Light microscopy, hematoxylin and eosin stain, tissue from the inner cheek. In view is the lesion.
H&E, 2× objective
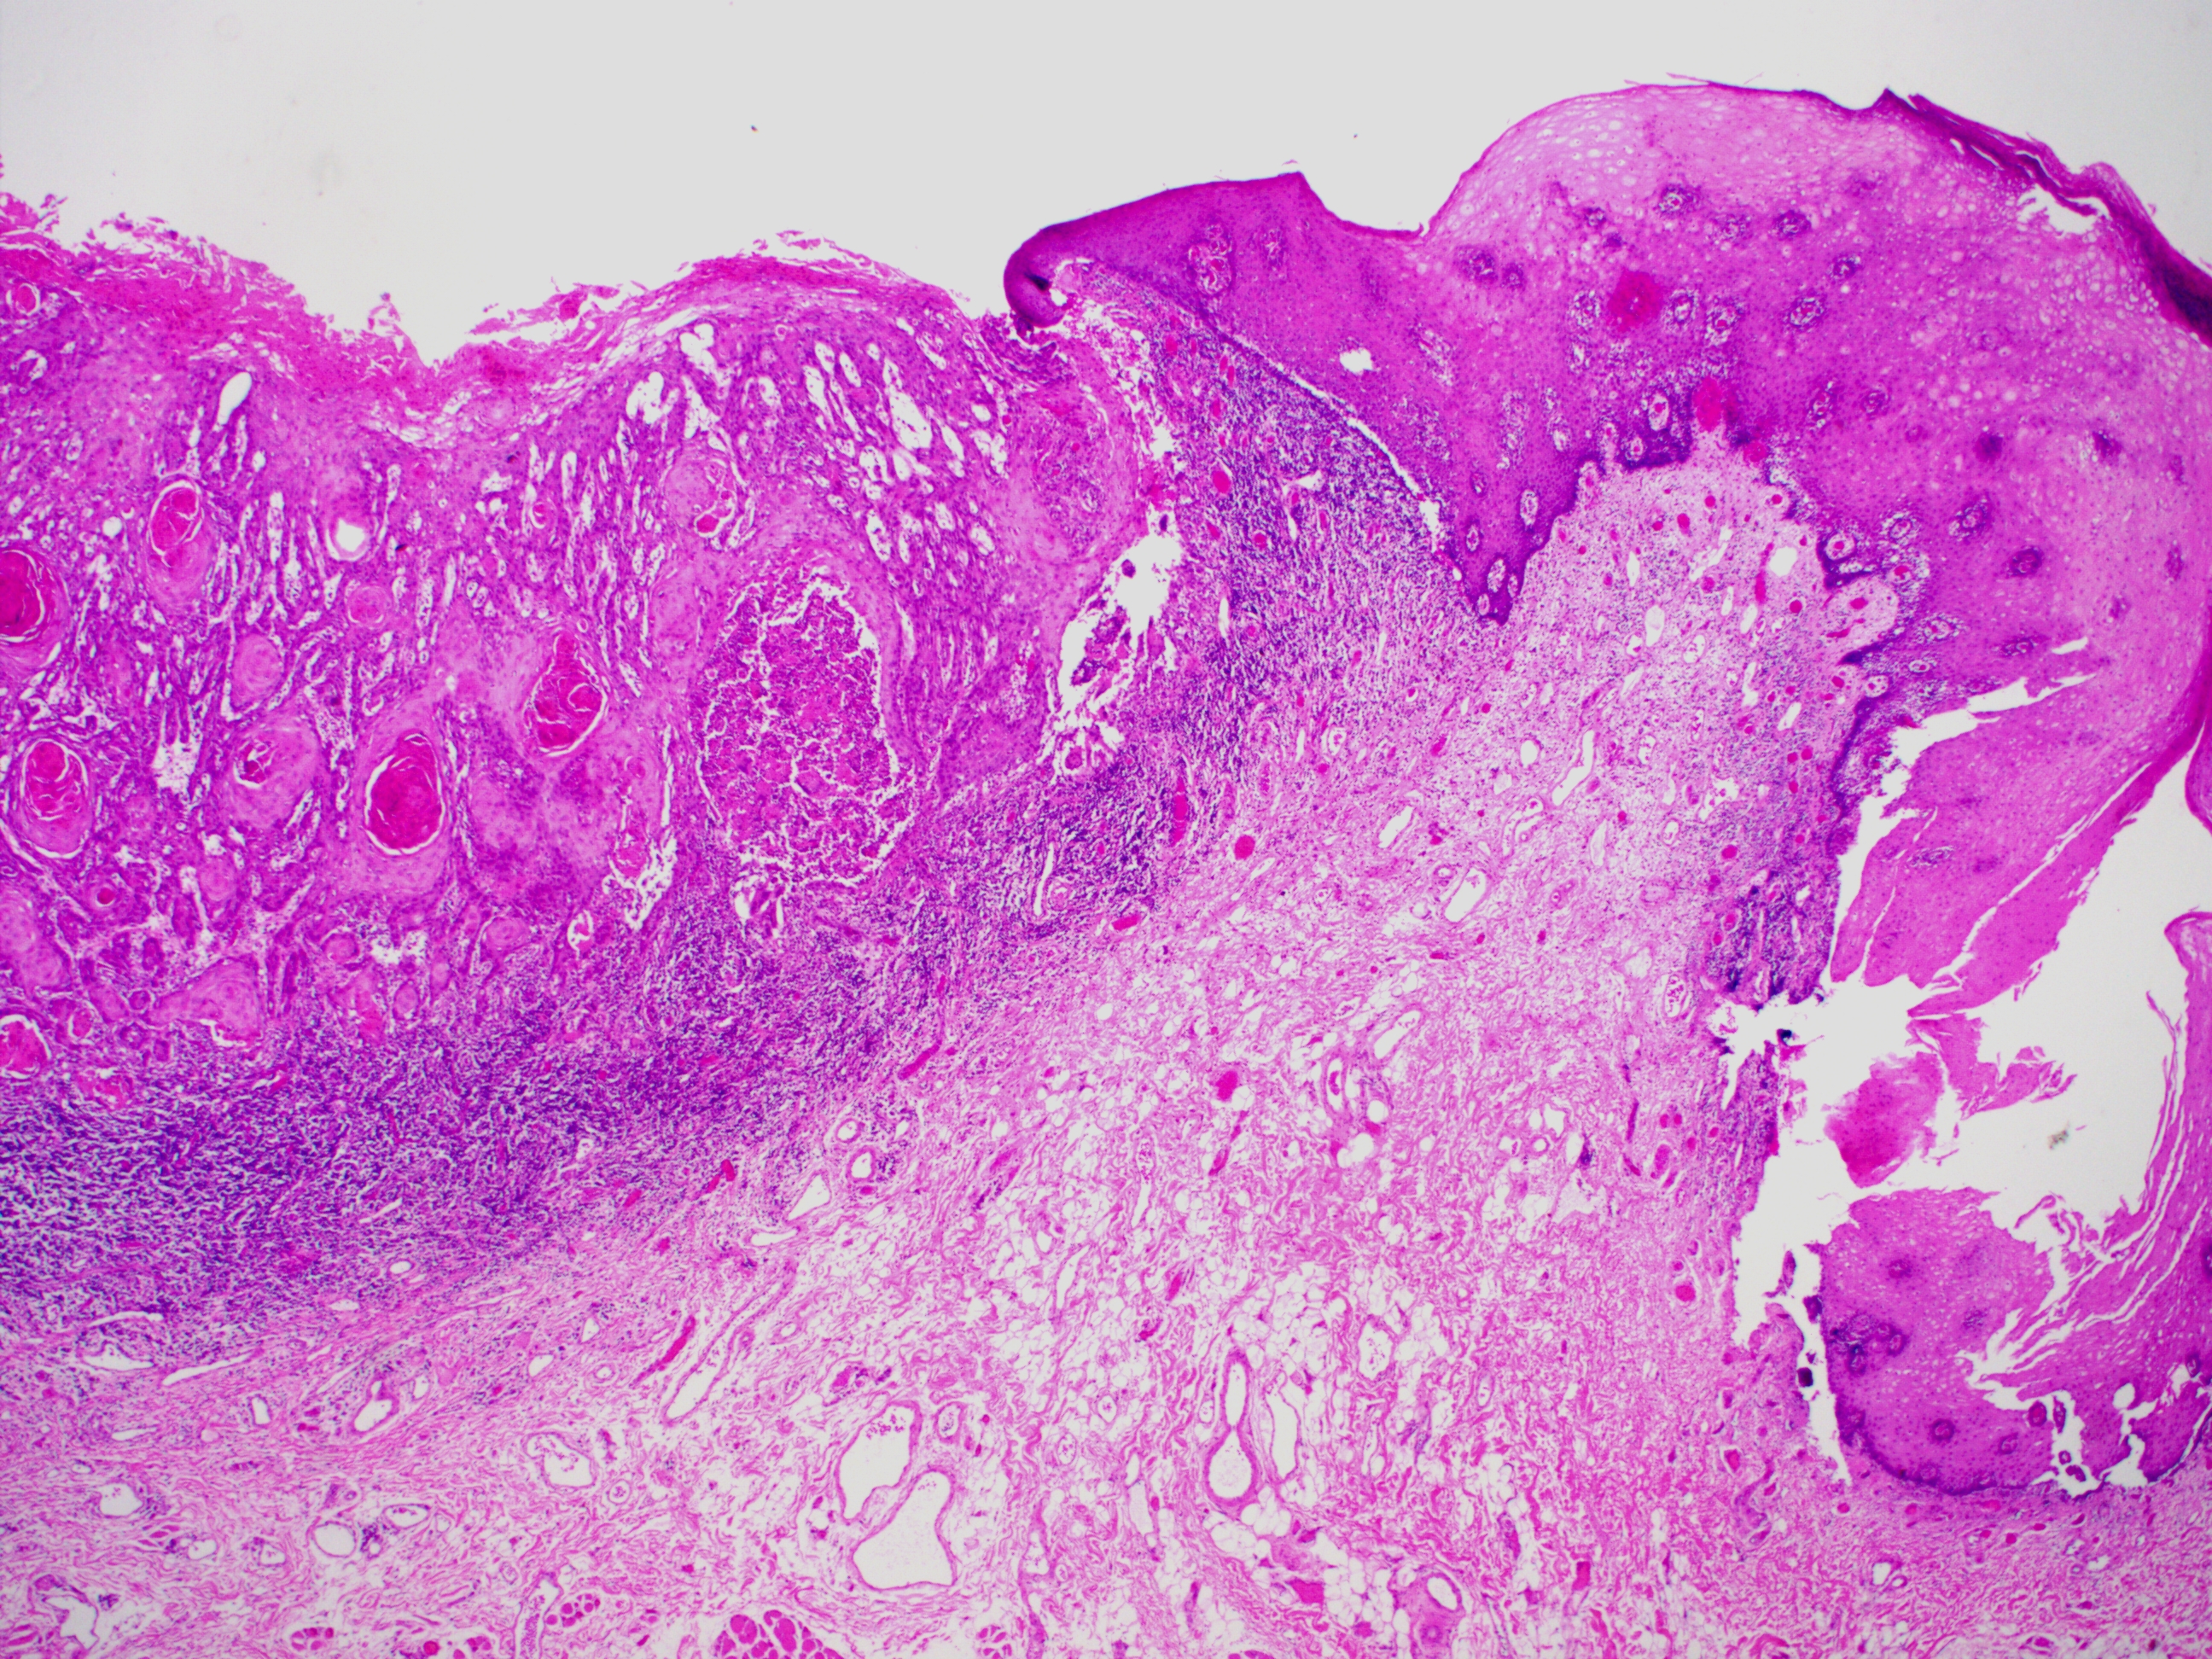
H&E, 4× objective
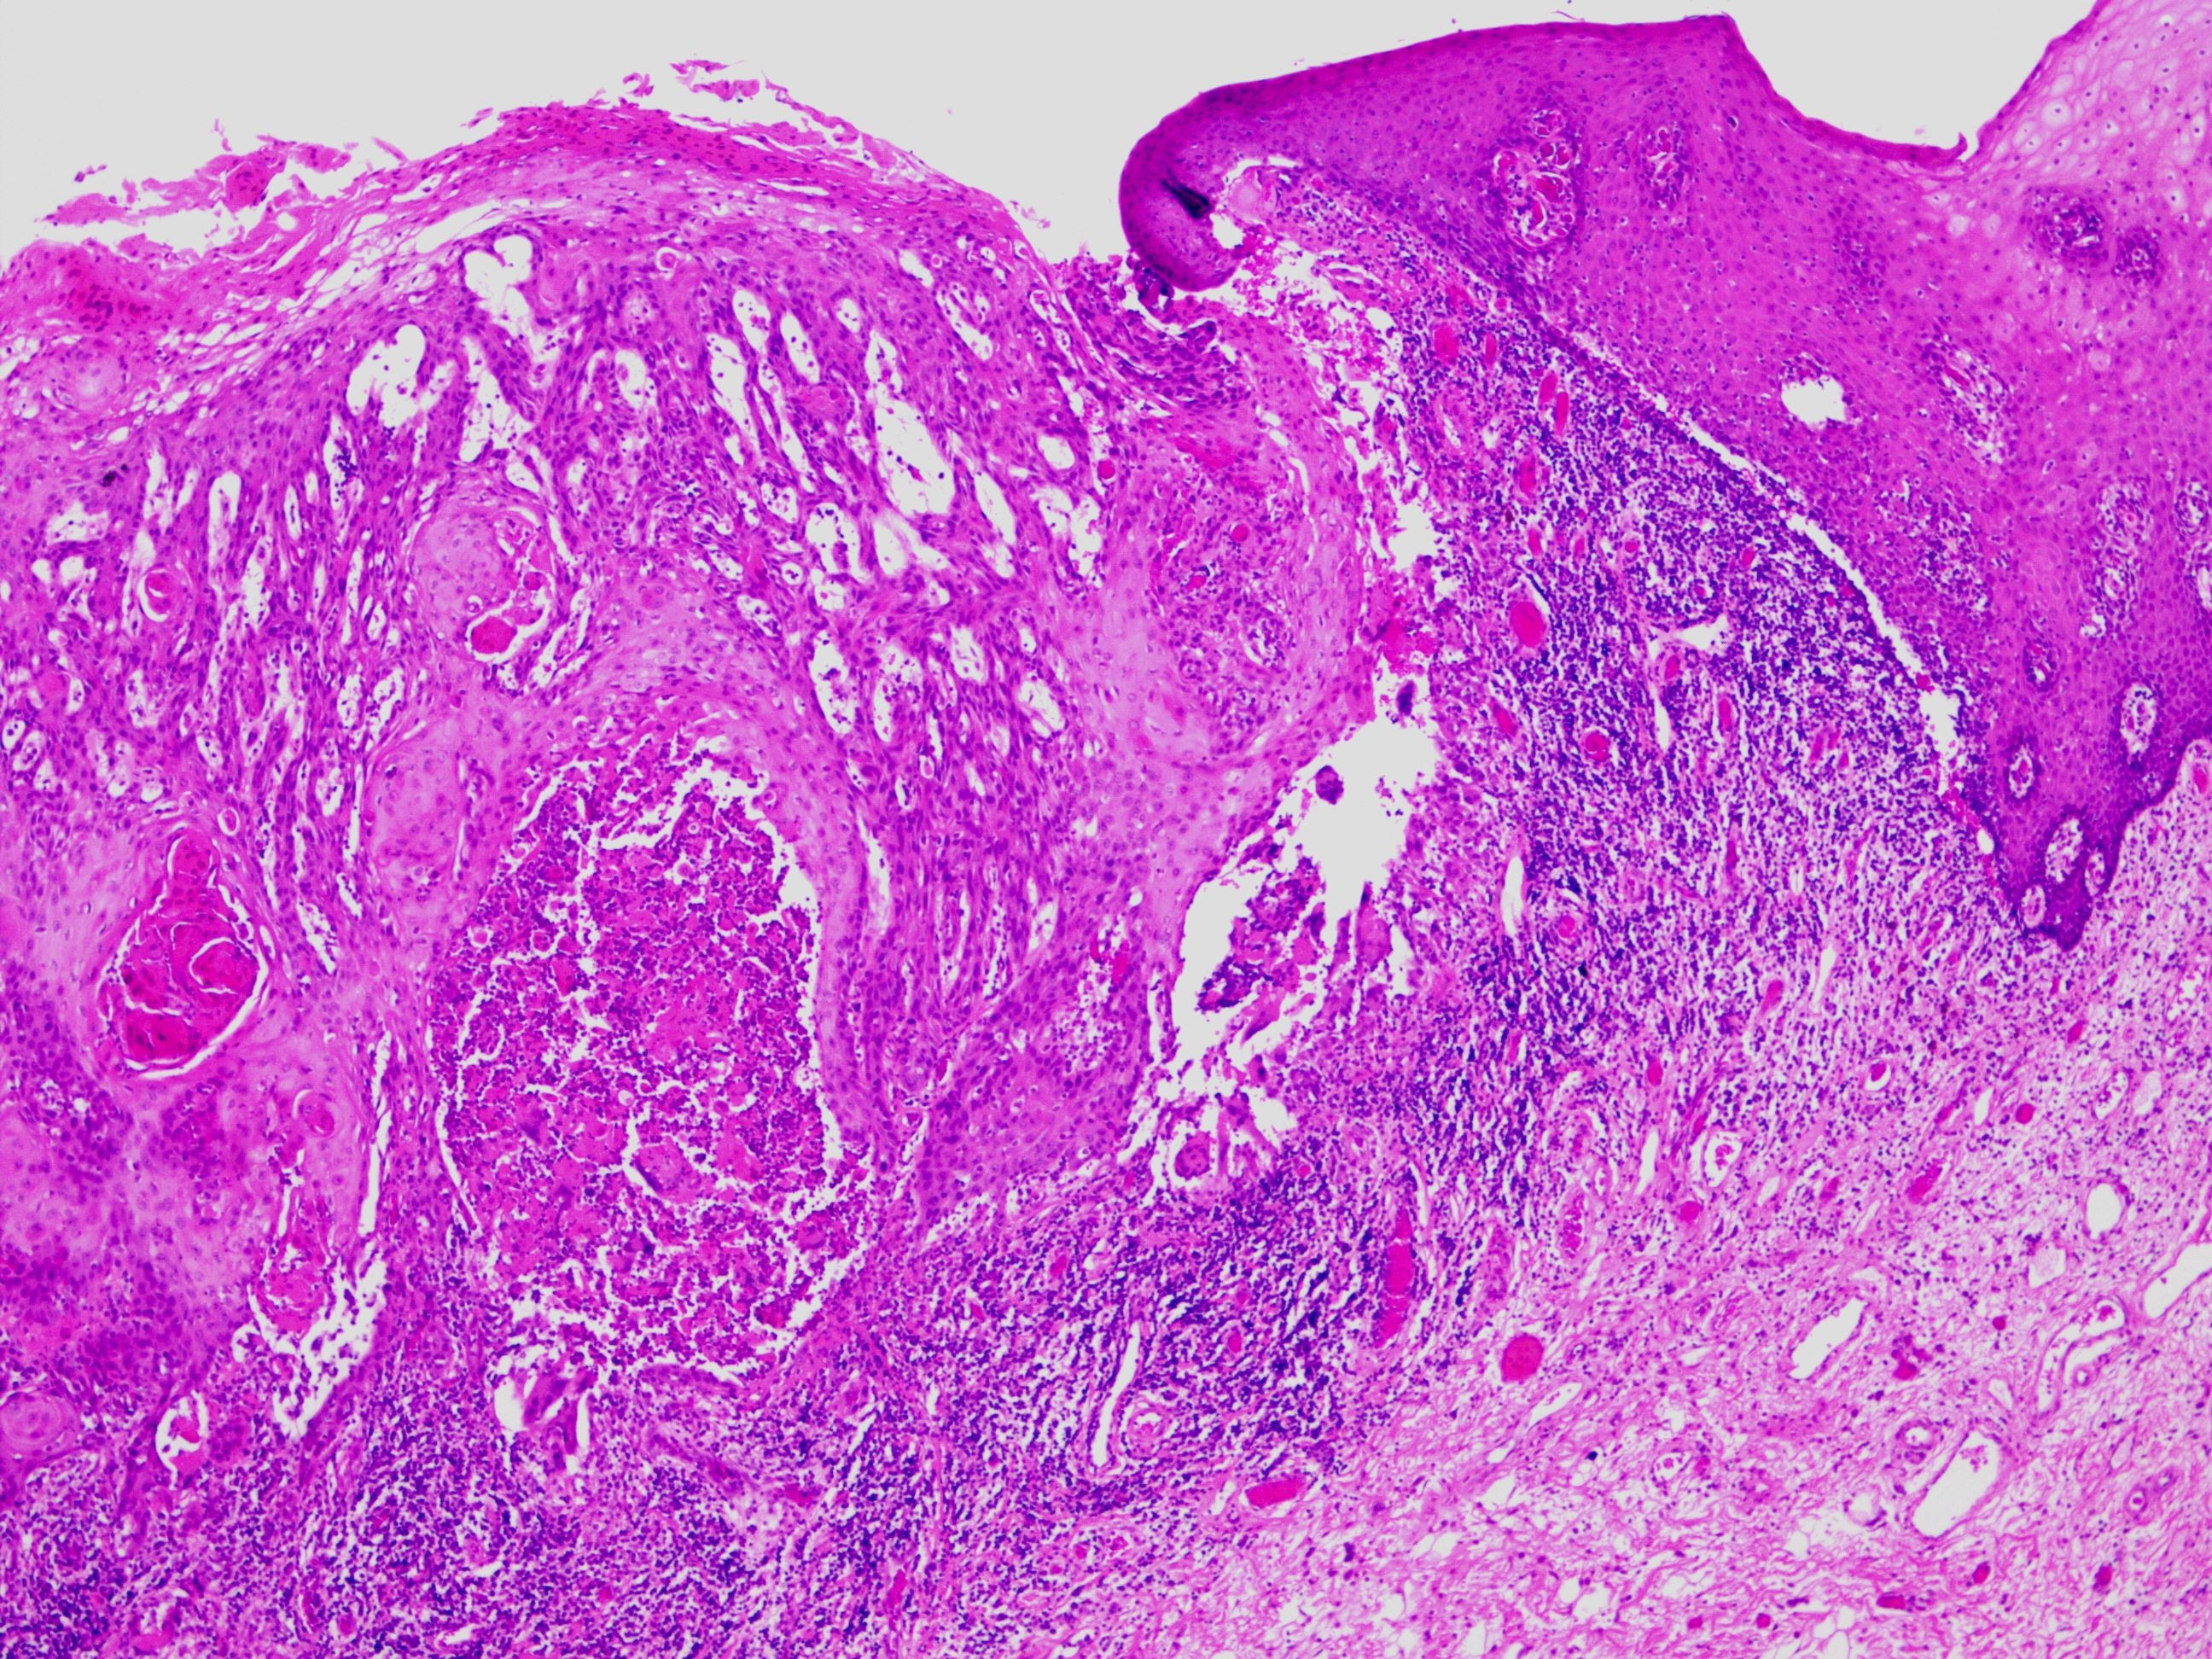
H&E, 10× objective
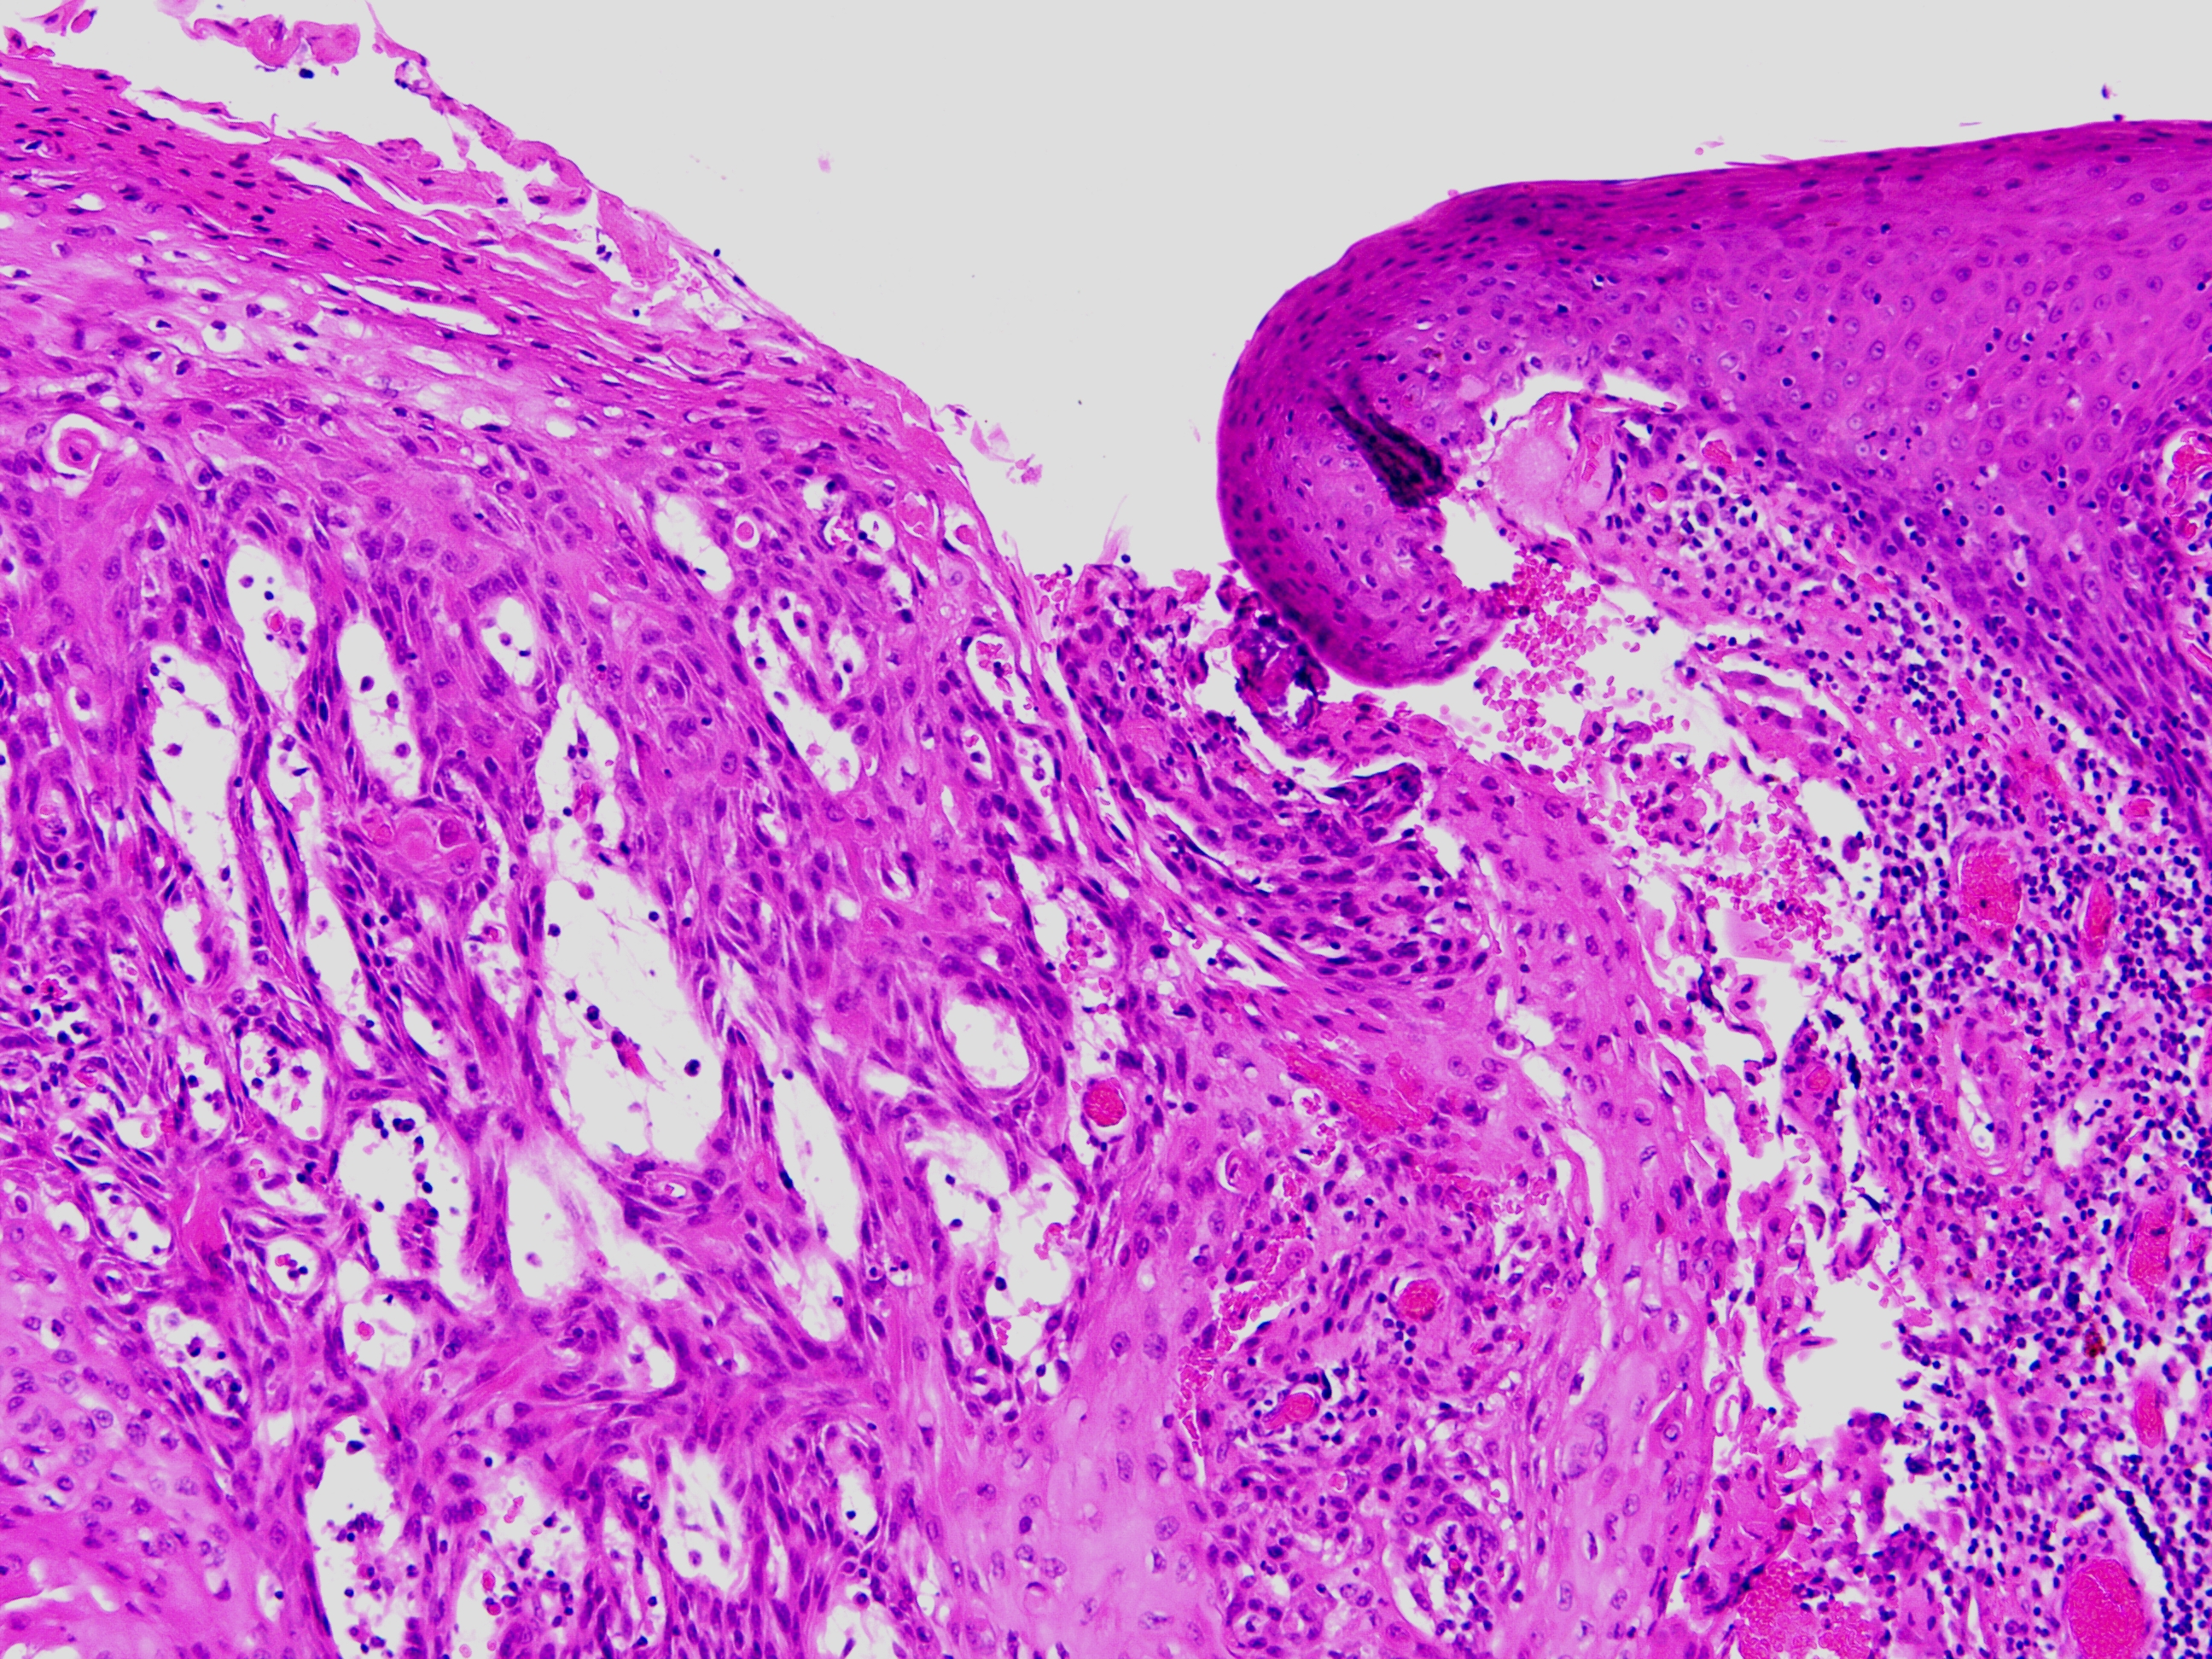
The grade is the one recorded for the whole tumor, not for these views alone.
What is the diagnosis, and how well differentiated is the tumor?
Well differentiated squamous cell carcinoma of the buccal mucosa.